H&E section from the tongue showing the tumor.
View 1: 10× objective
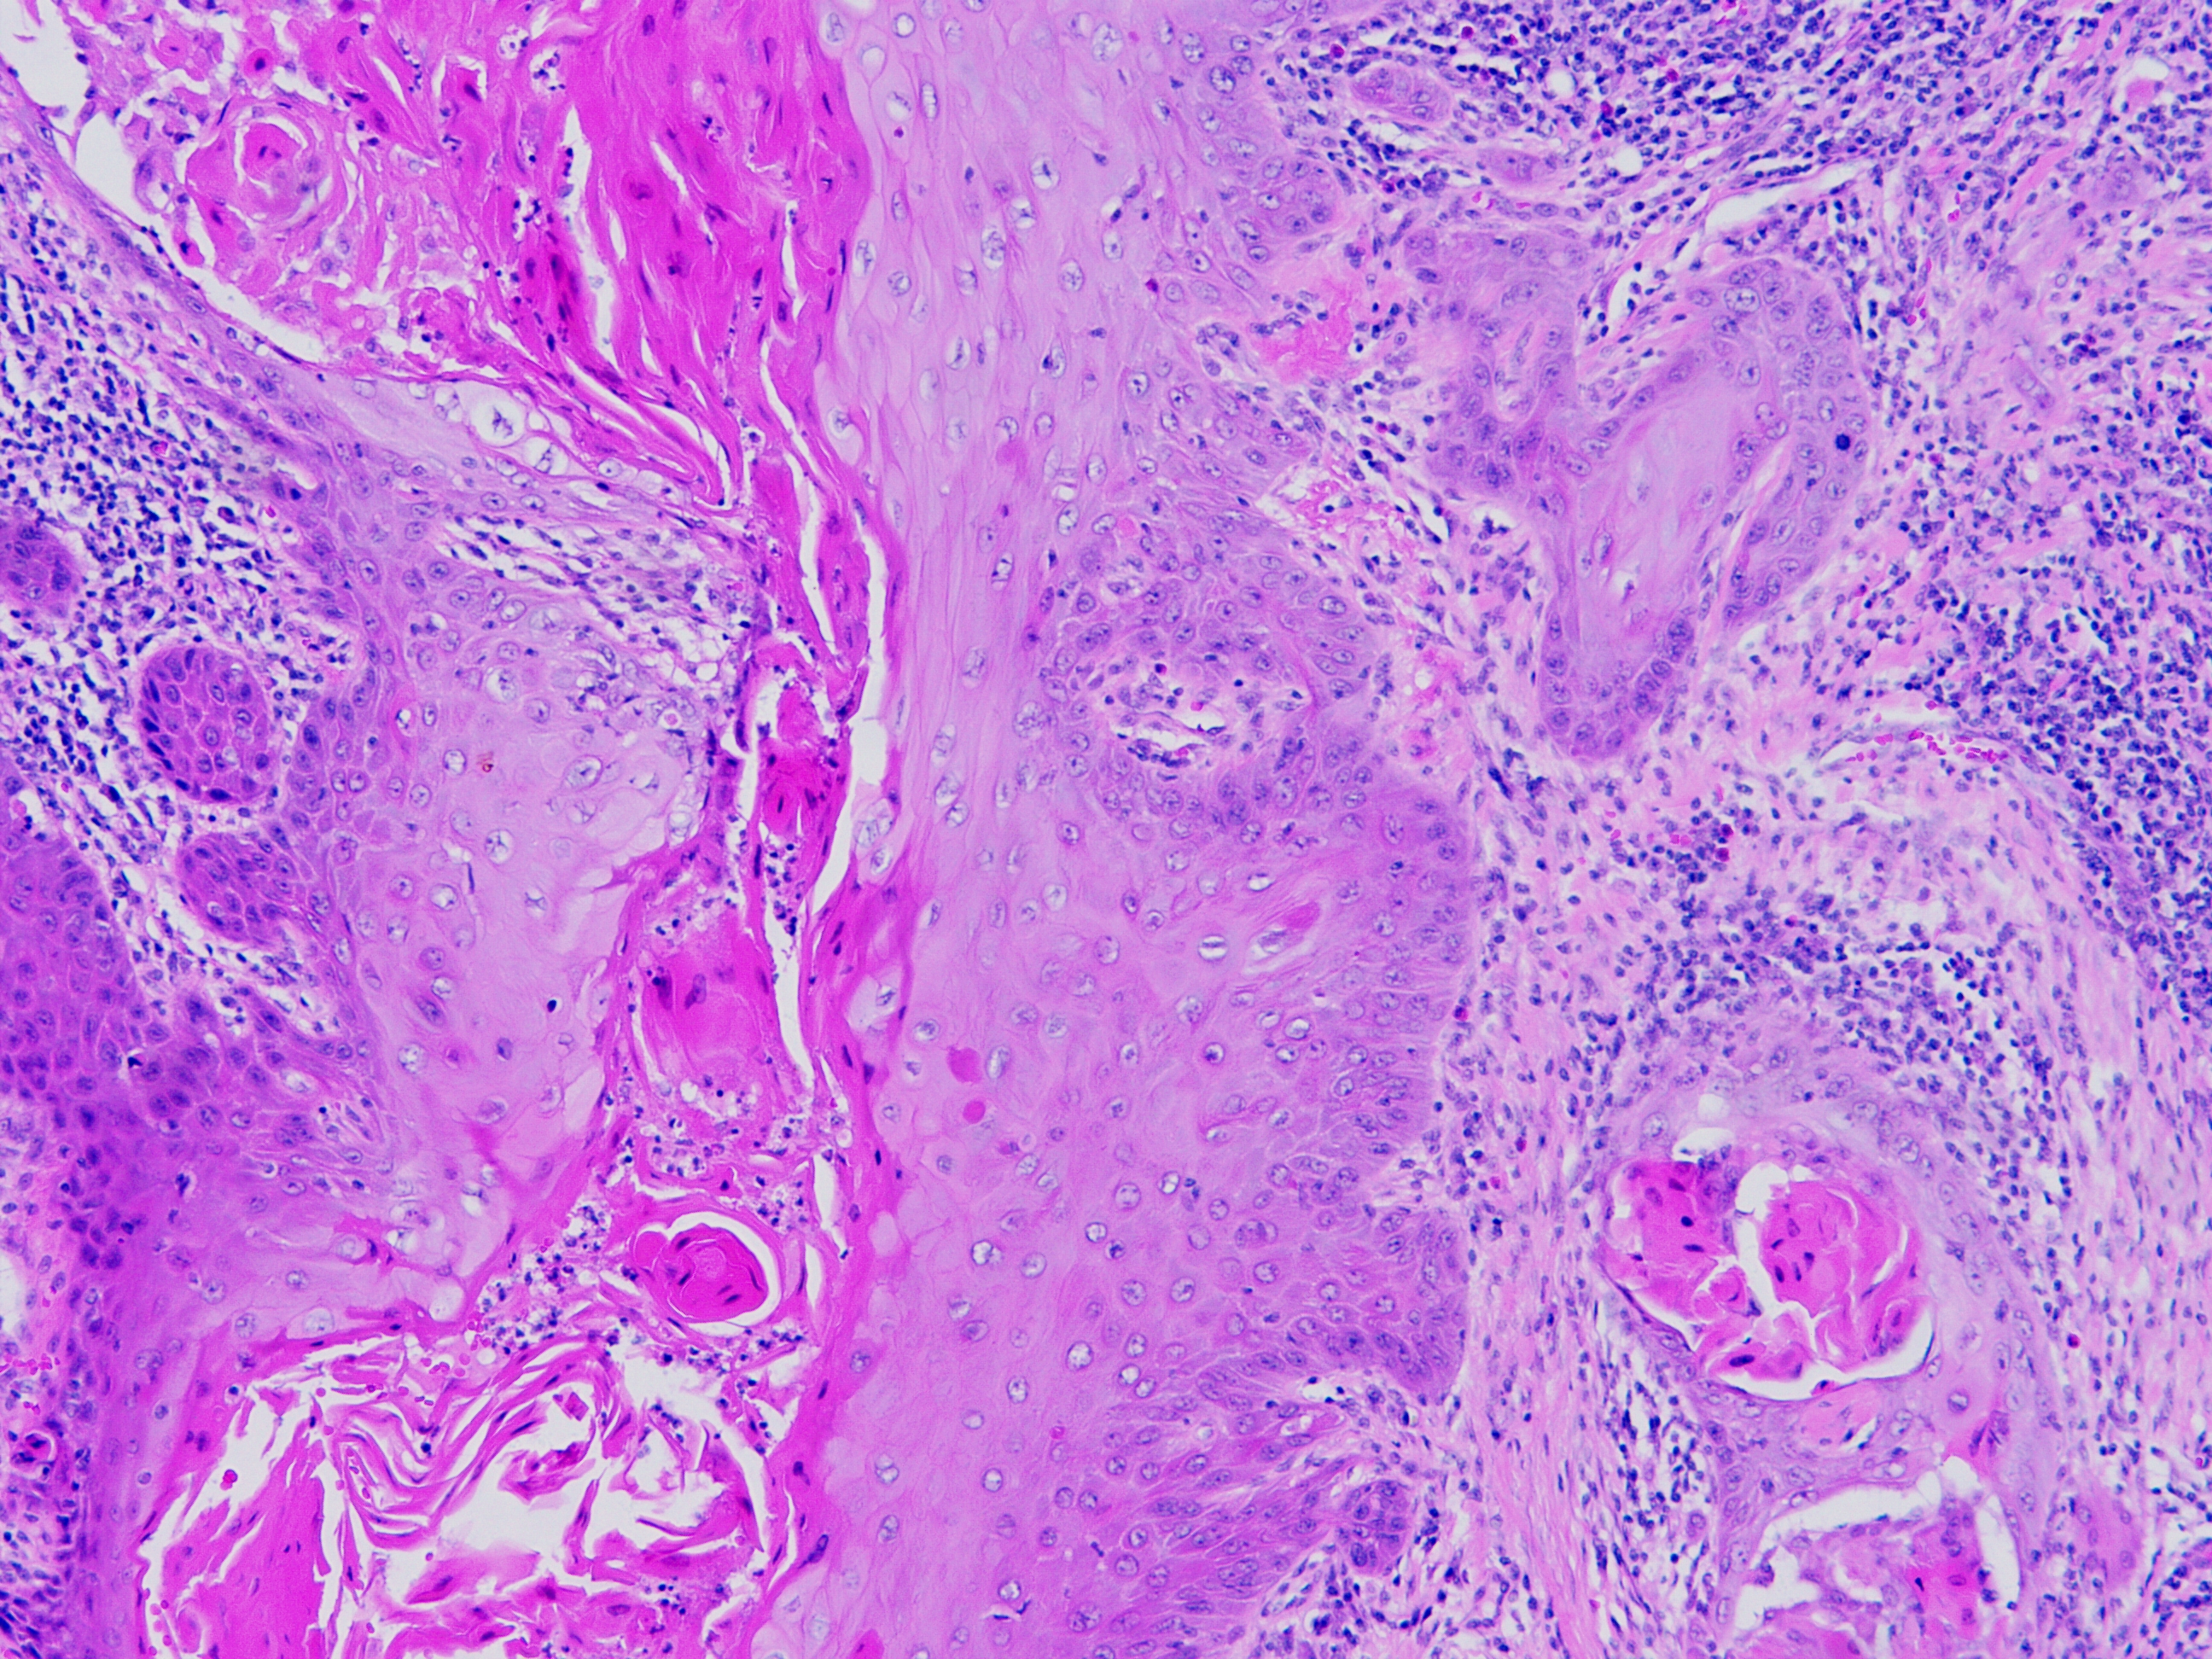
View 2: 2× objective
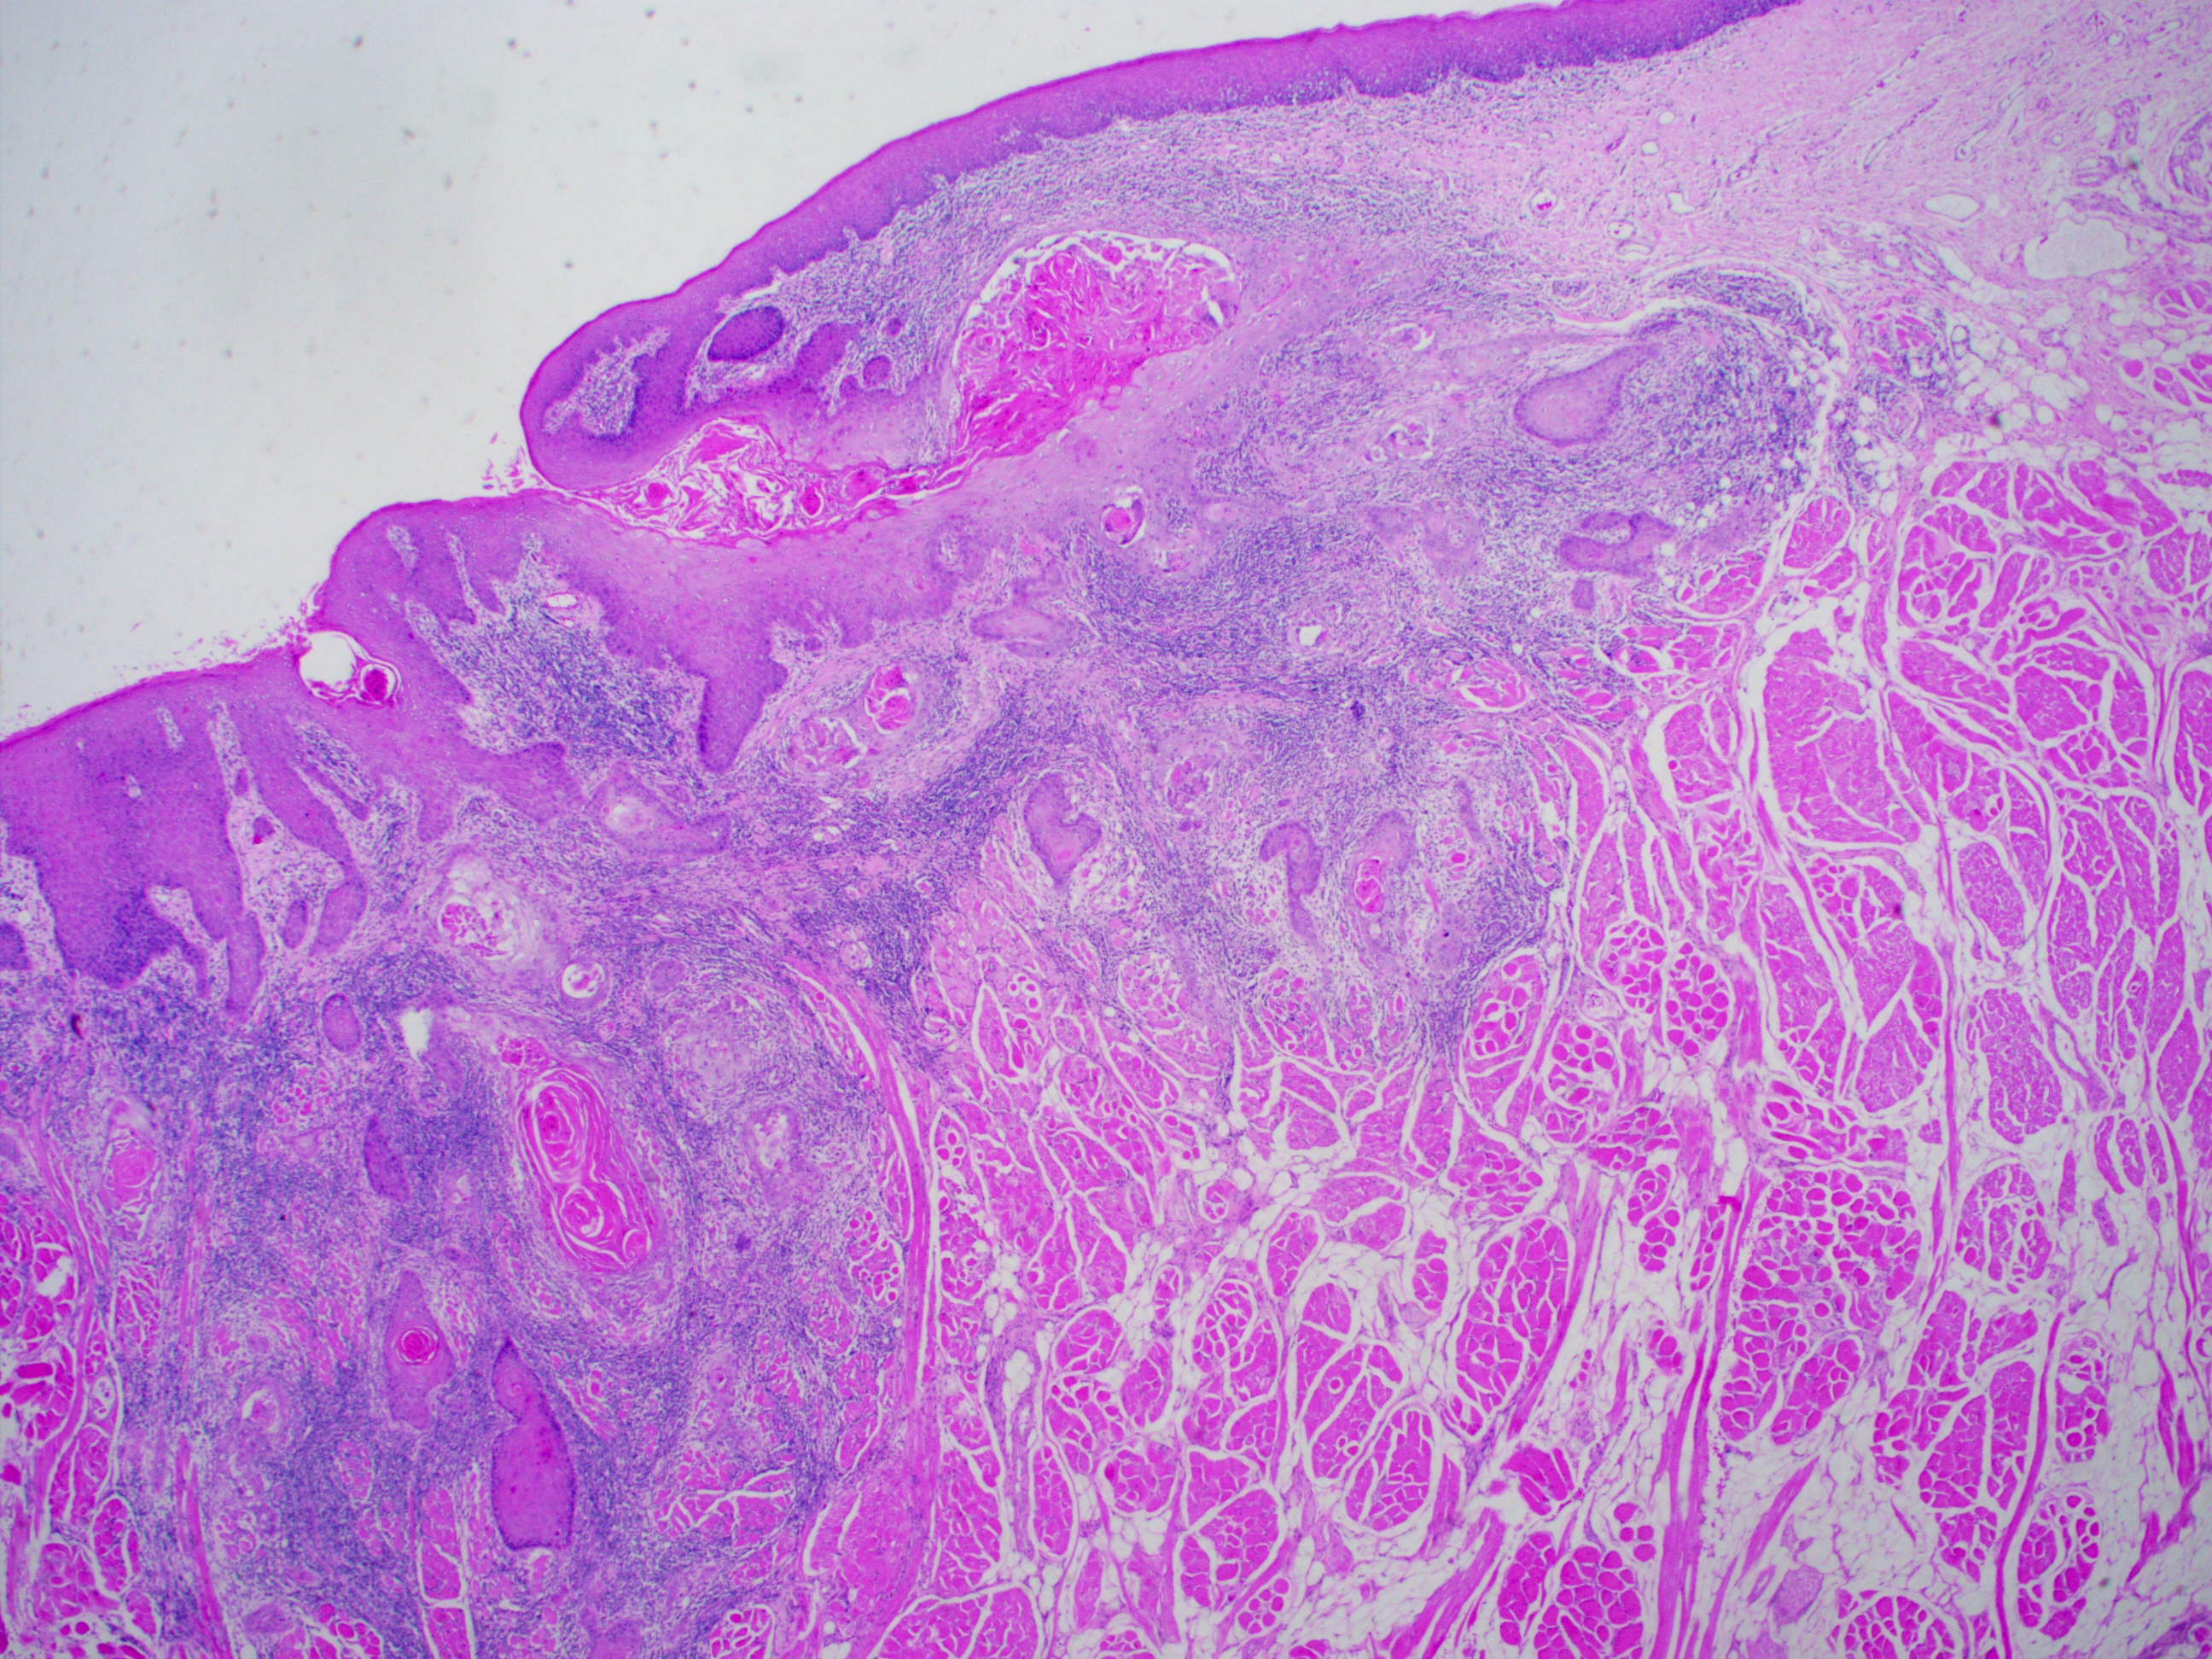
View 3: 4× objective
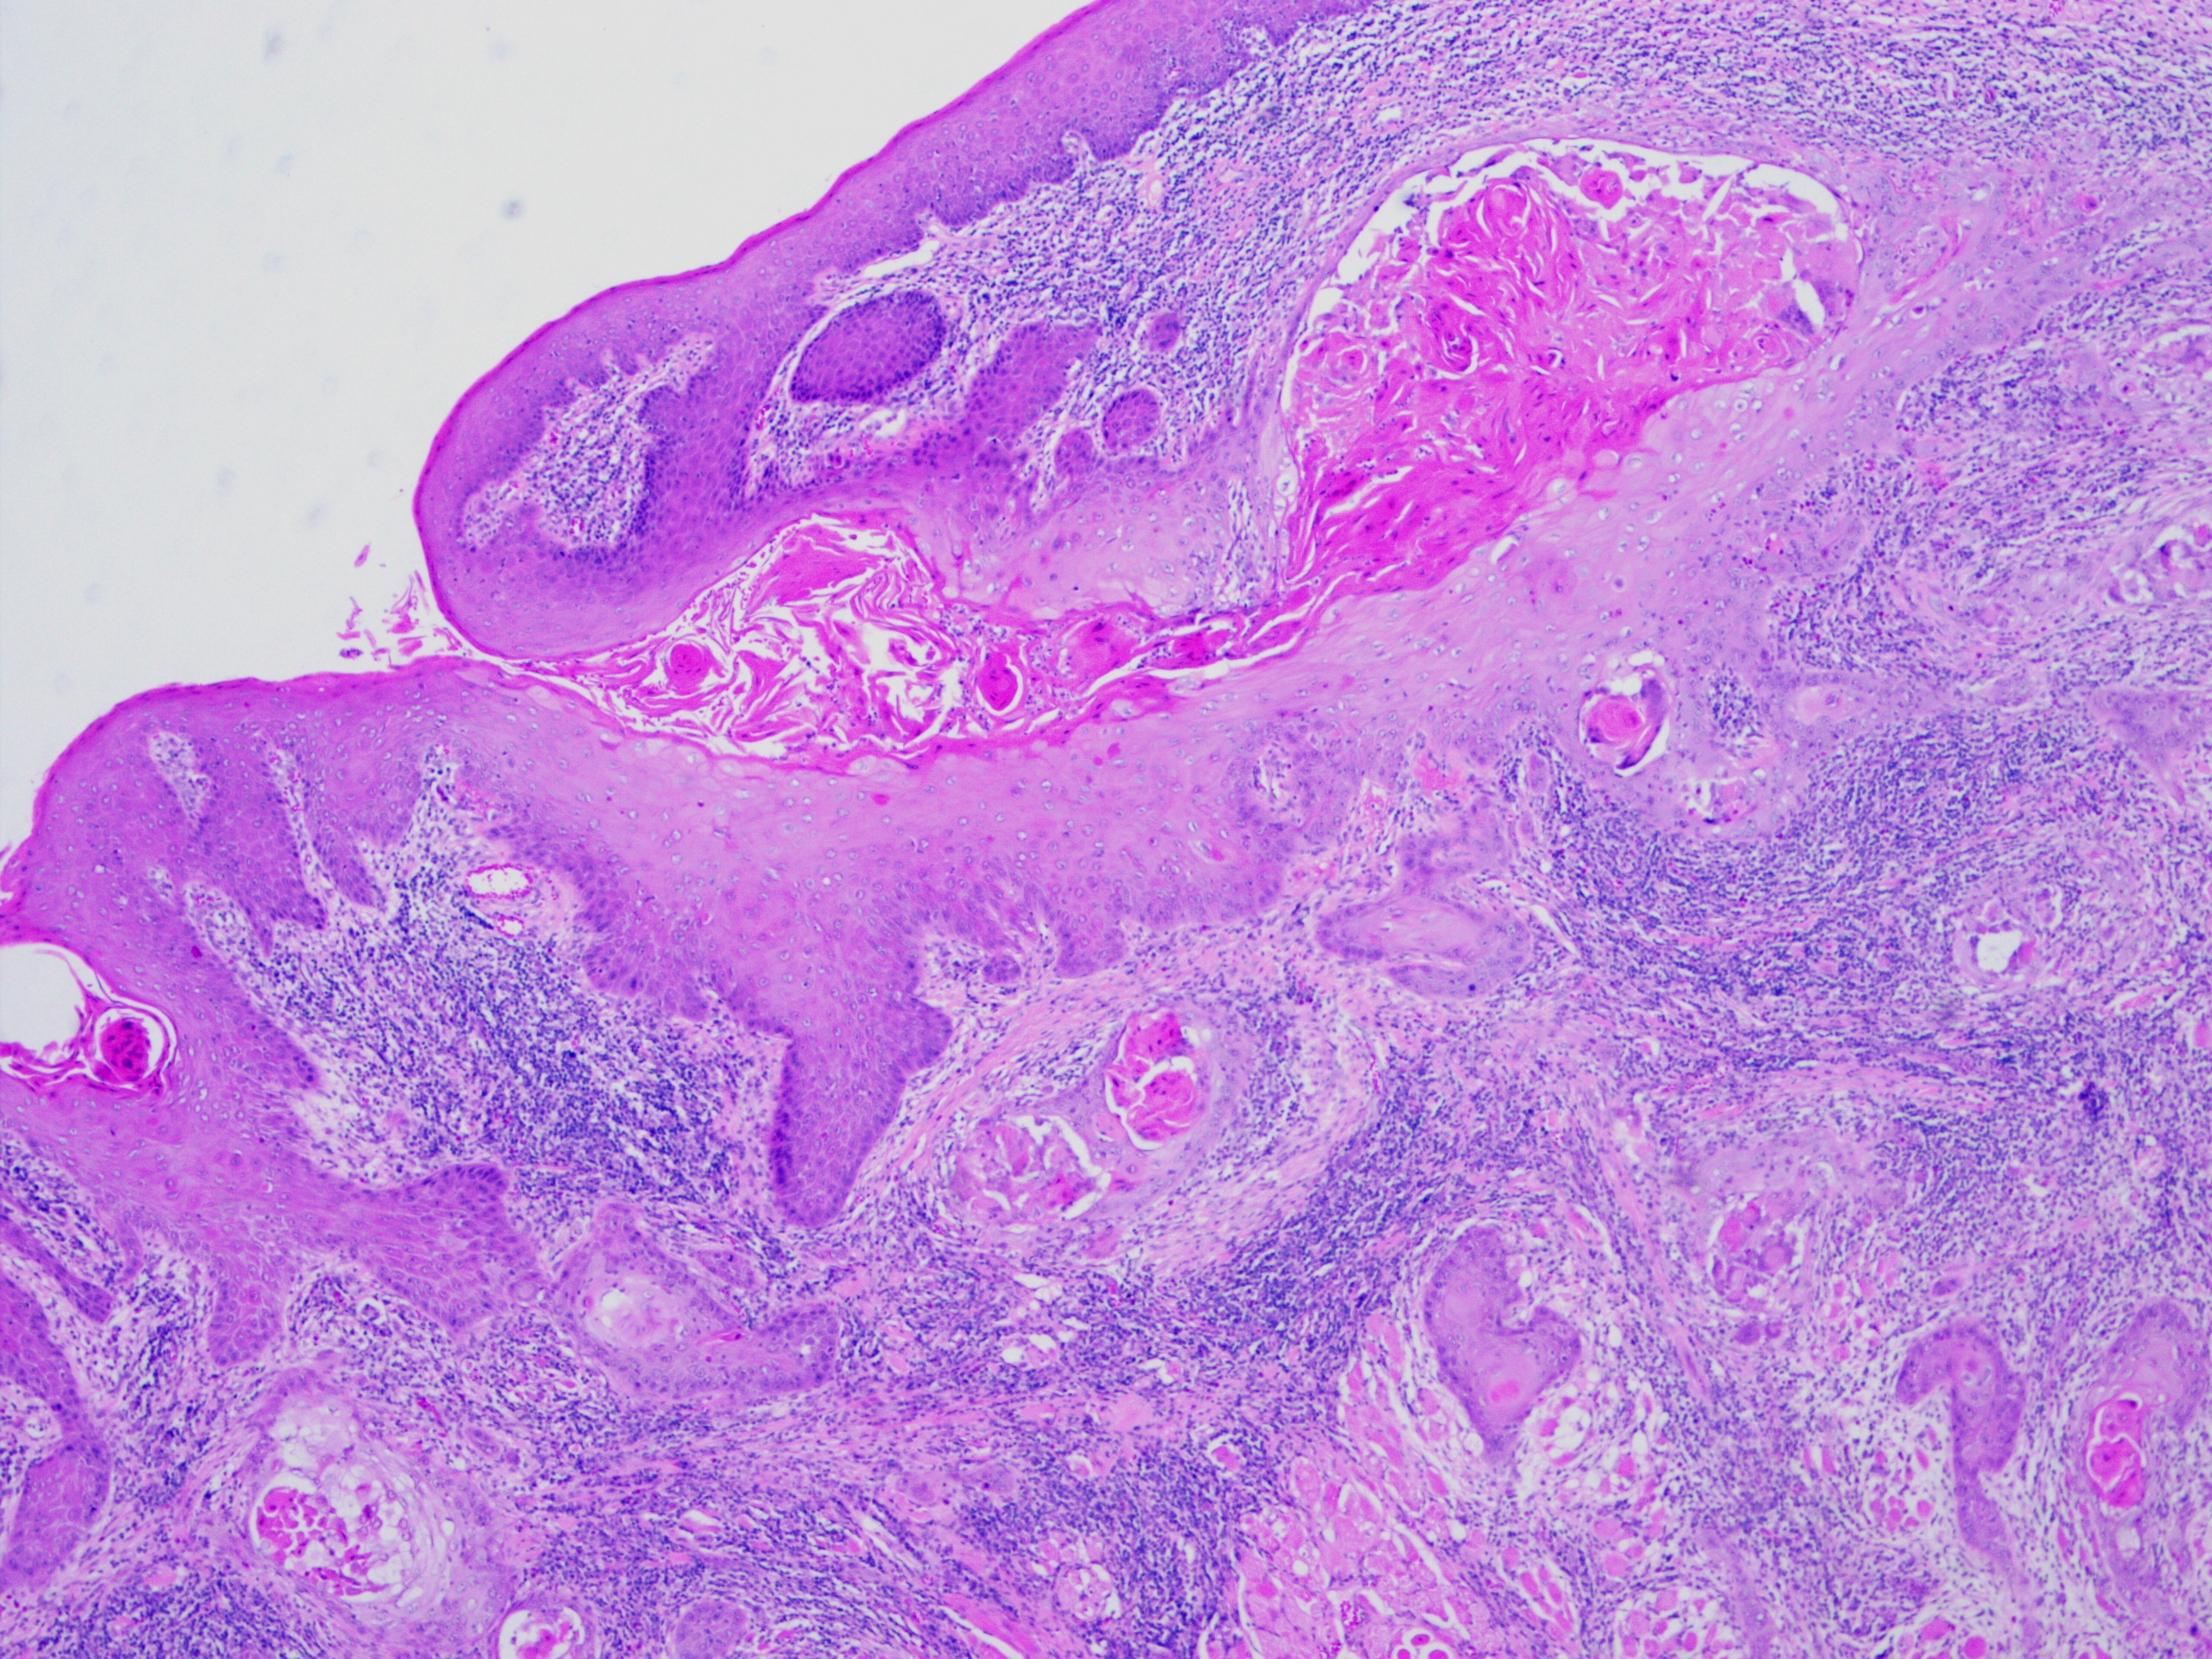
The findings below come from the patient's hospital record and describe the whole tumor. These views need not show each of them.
The recorded diagnosis is squamous cell carcinoma, well differentiated. The record also documents metastasis to head and neck lymph nodes. The record does not list vascular invasion or perineural invasion. The surgical margin was recorded as clear of tumor.